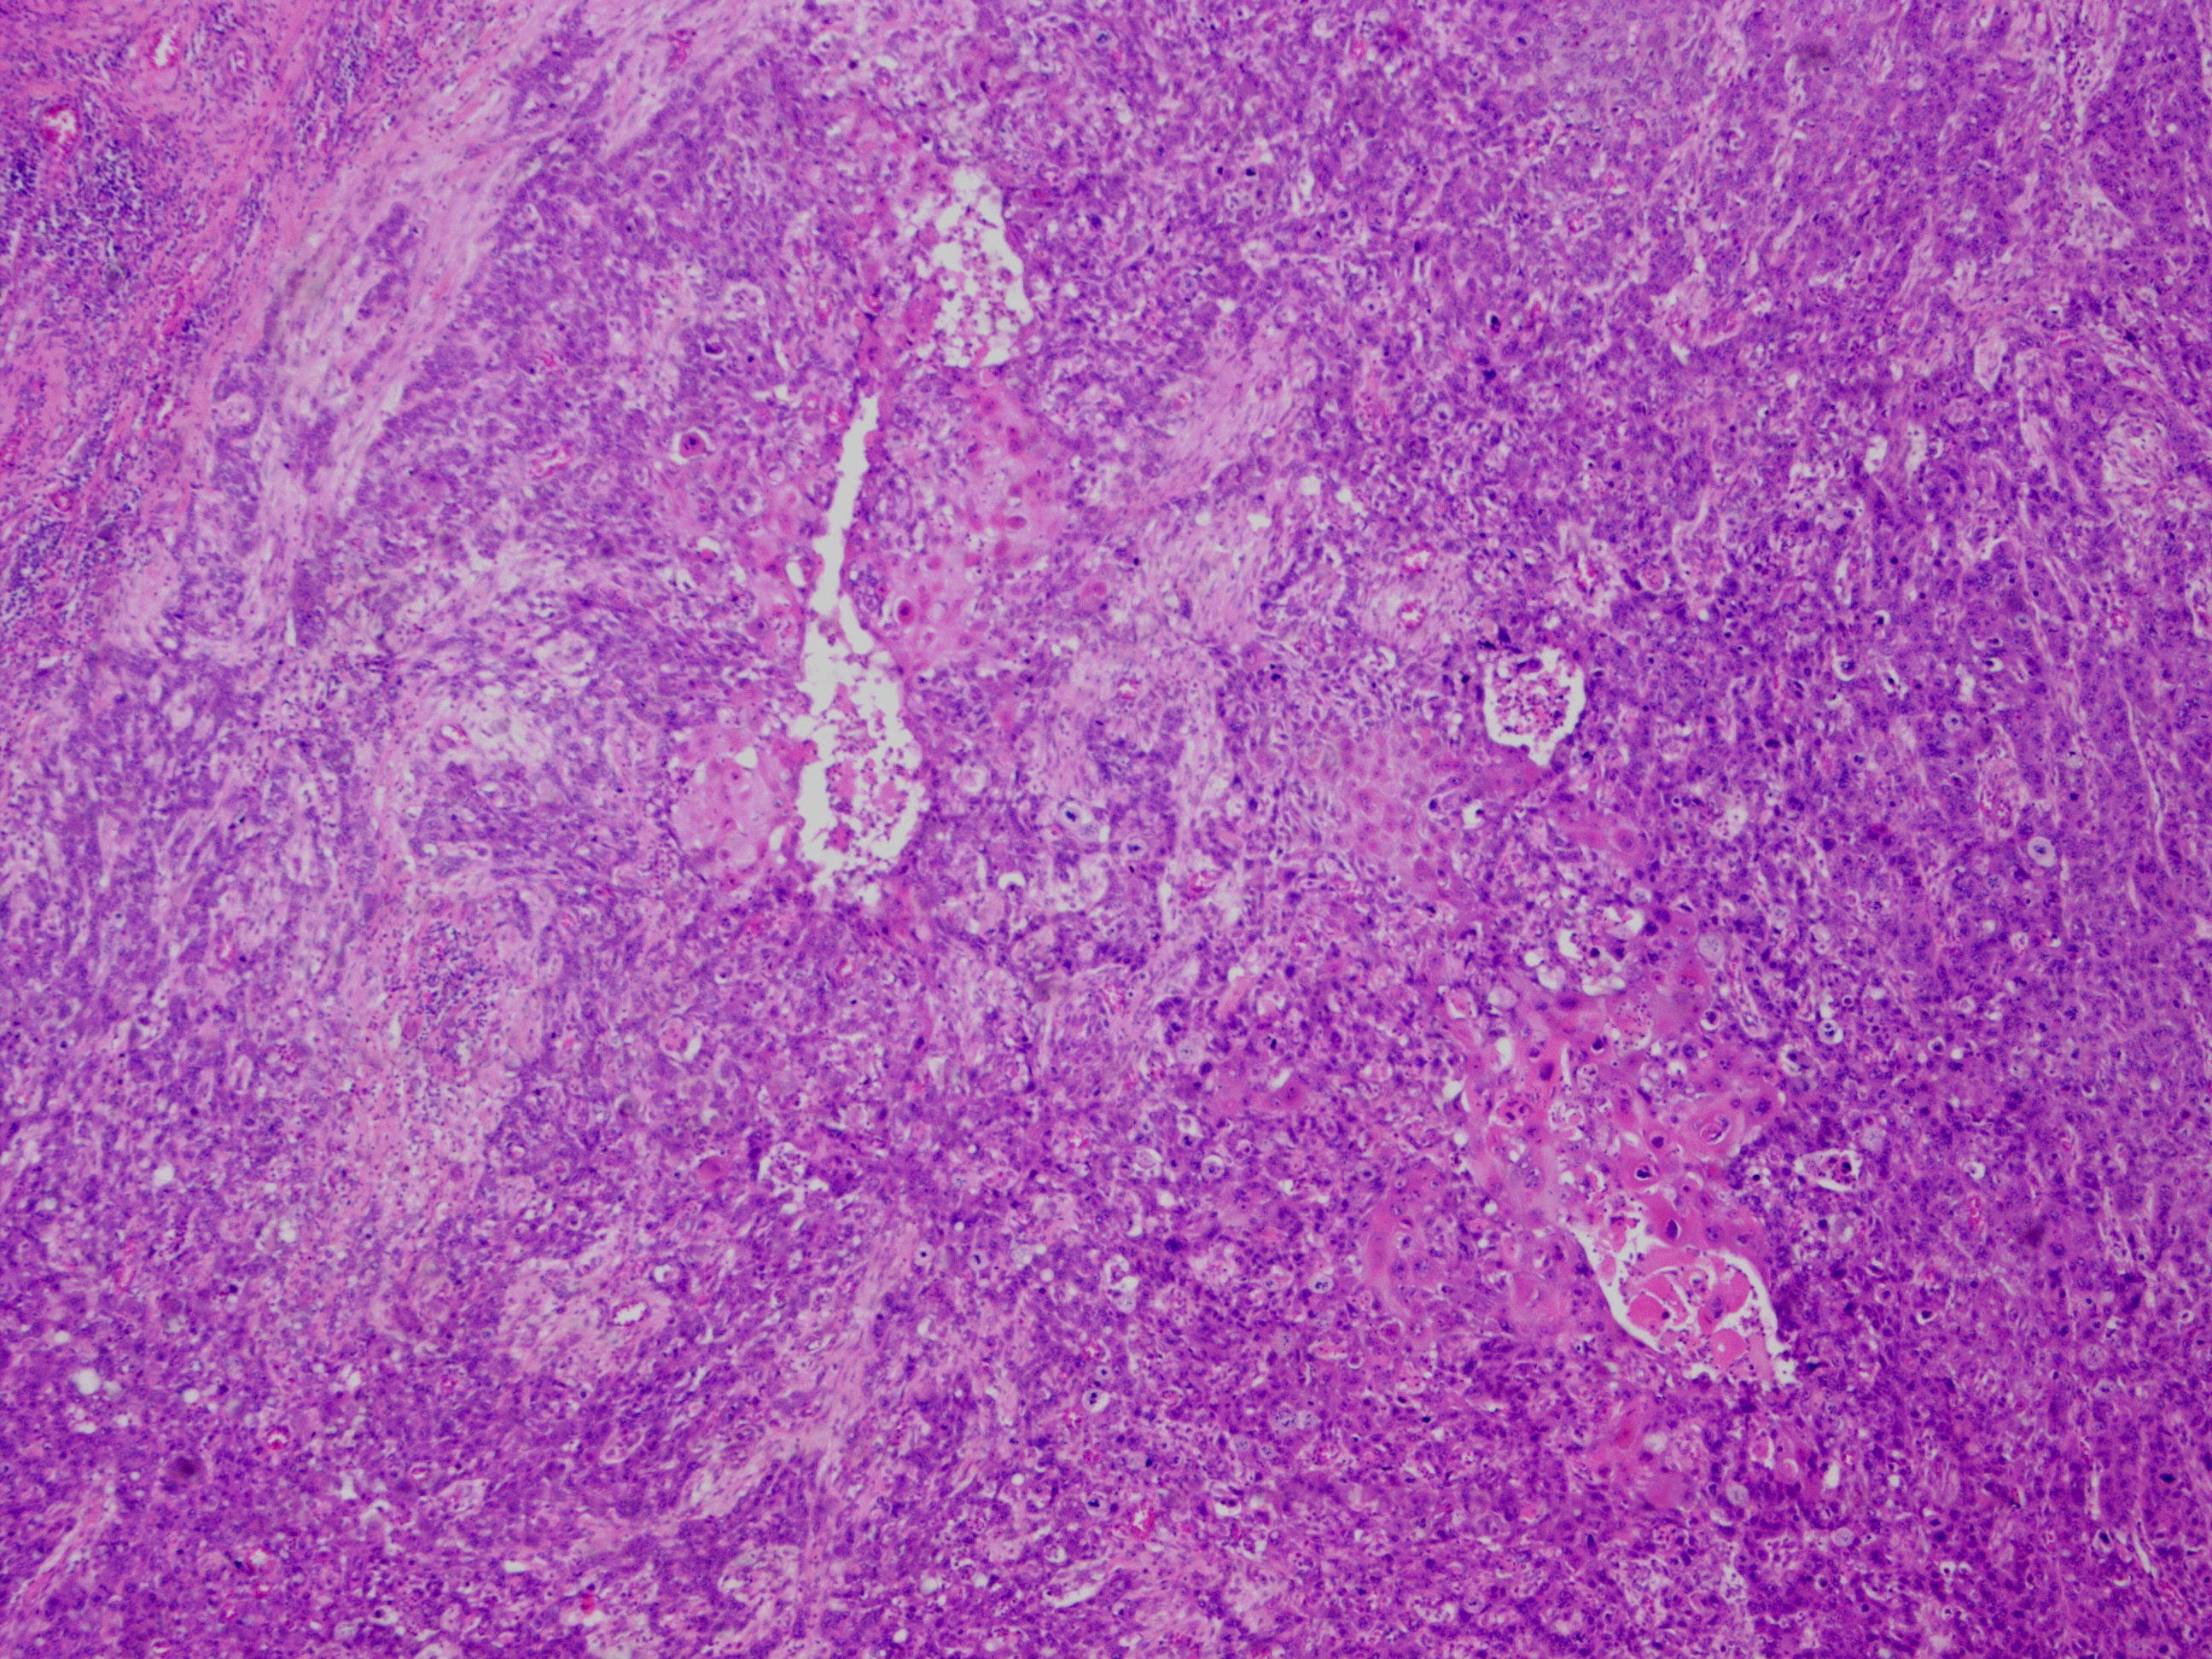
View 1: original magnification x40.
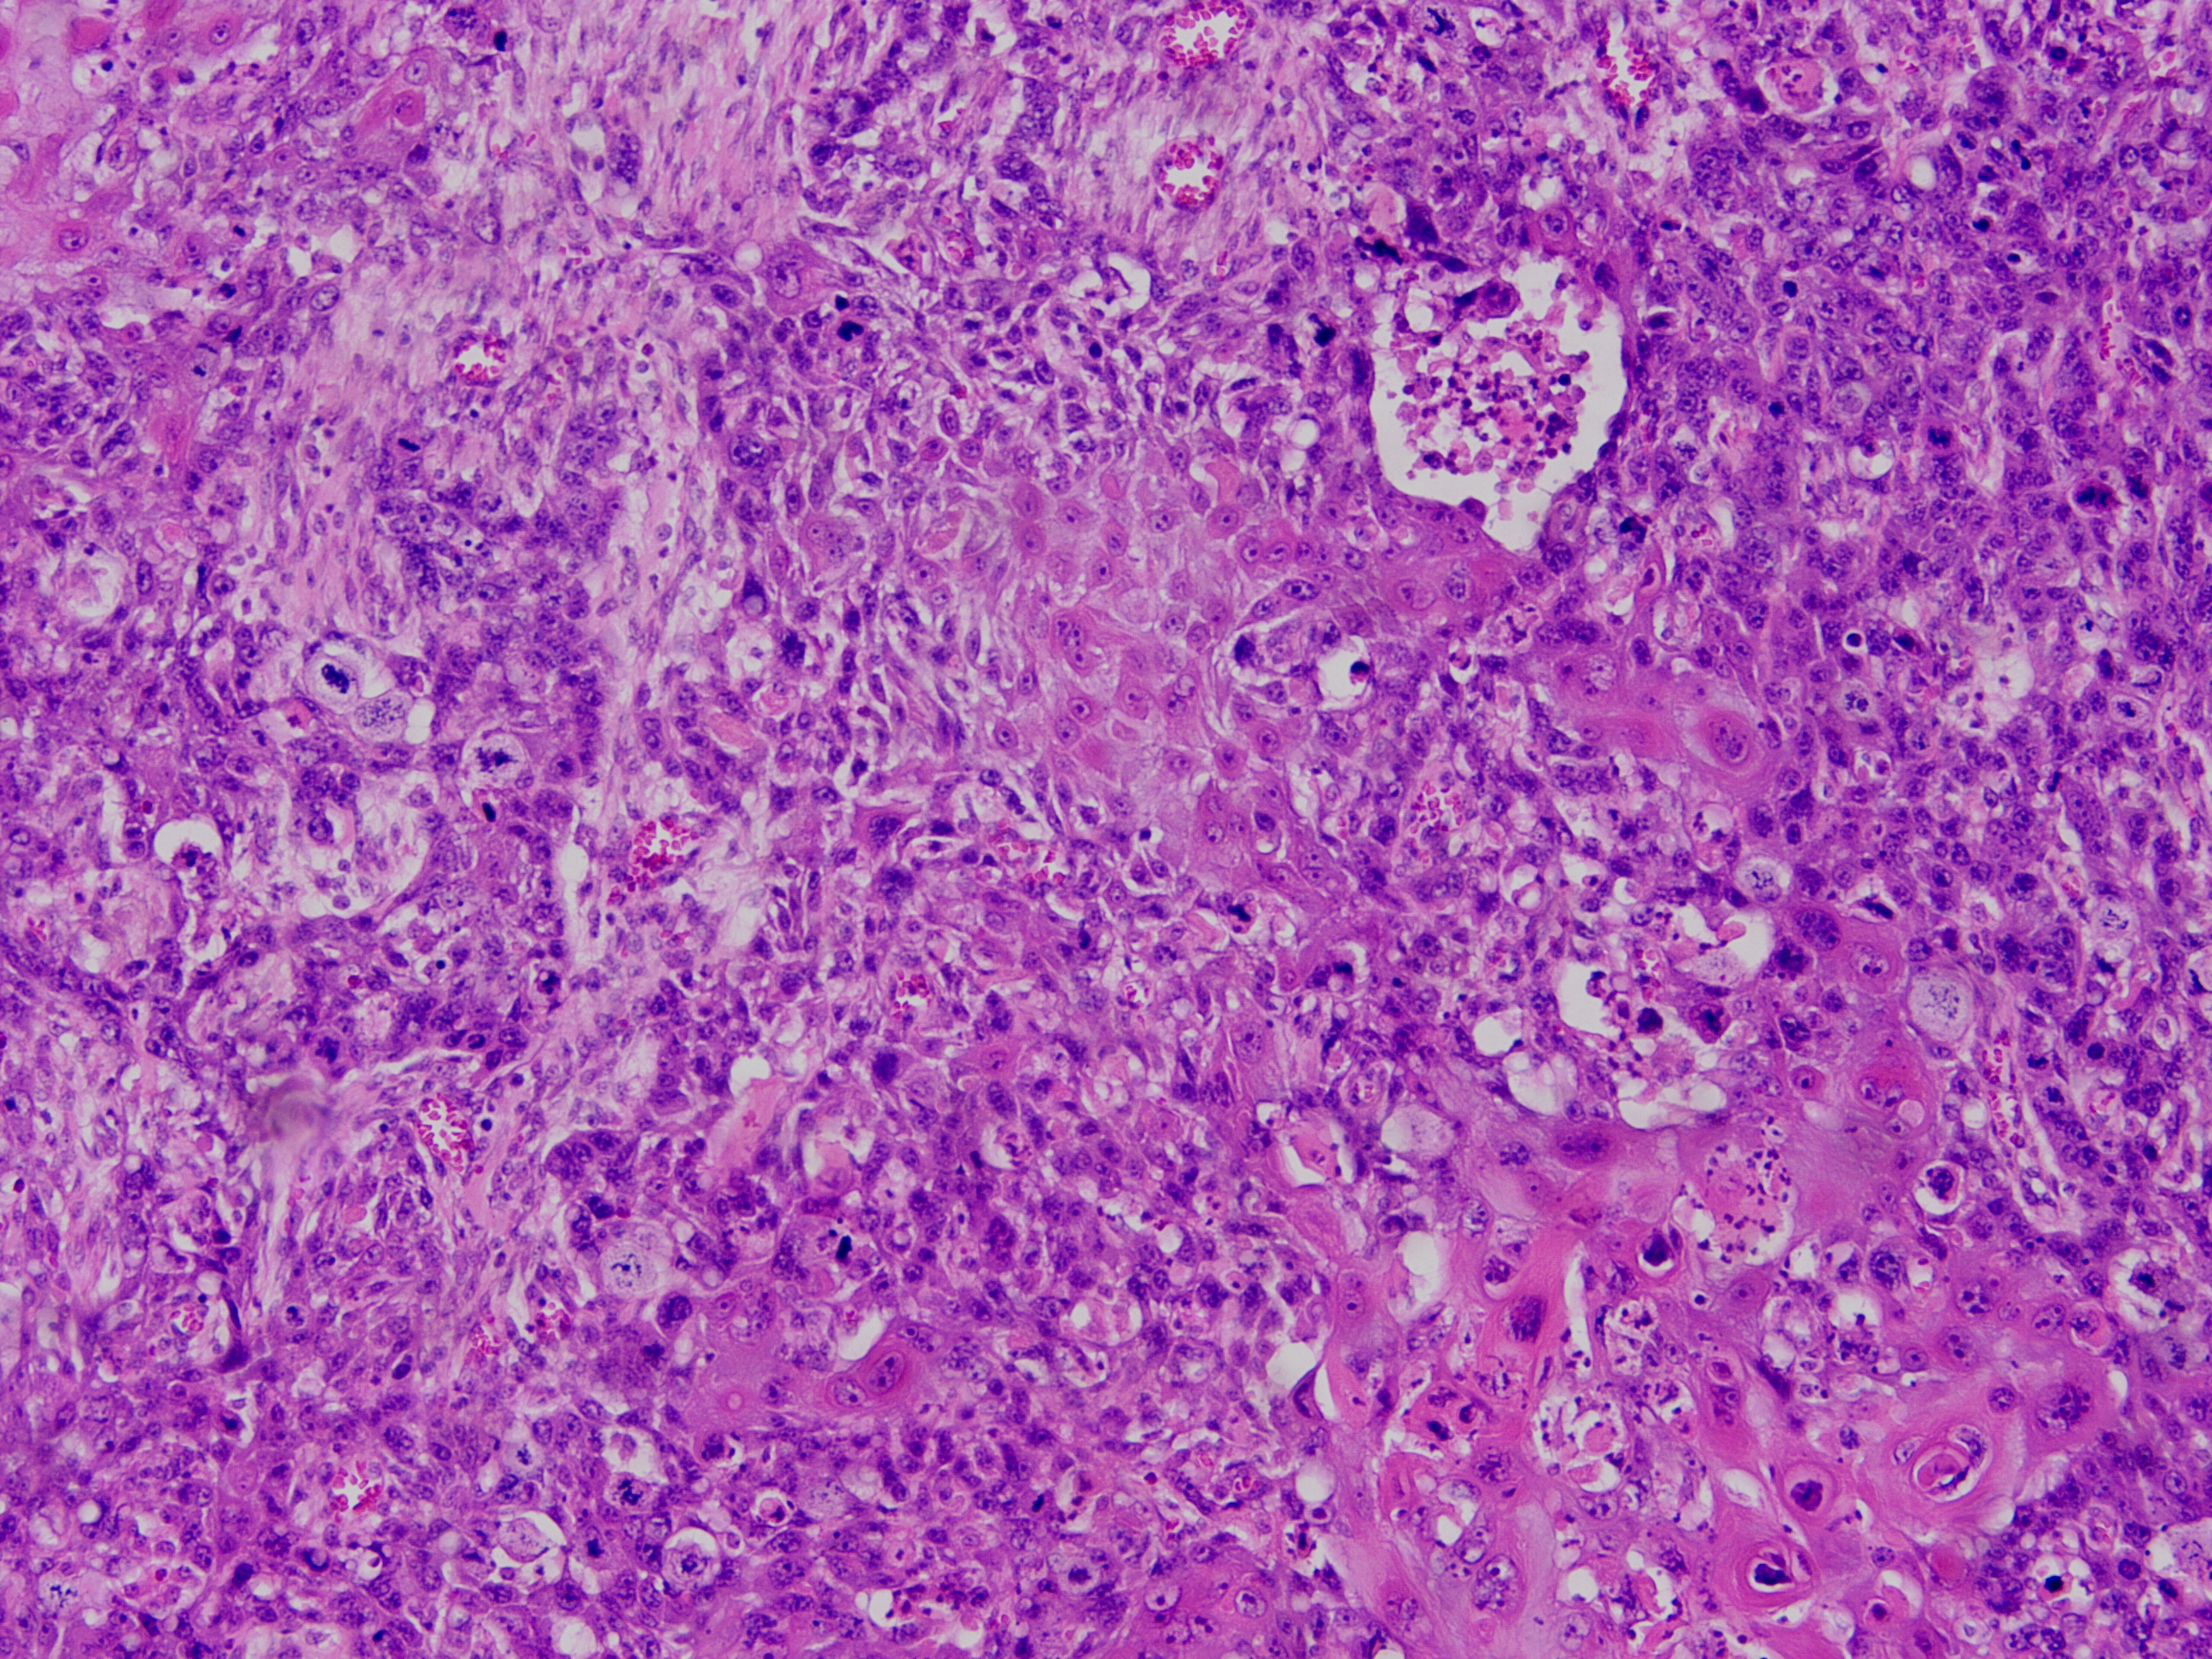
View 2: original magnification x100.
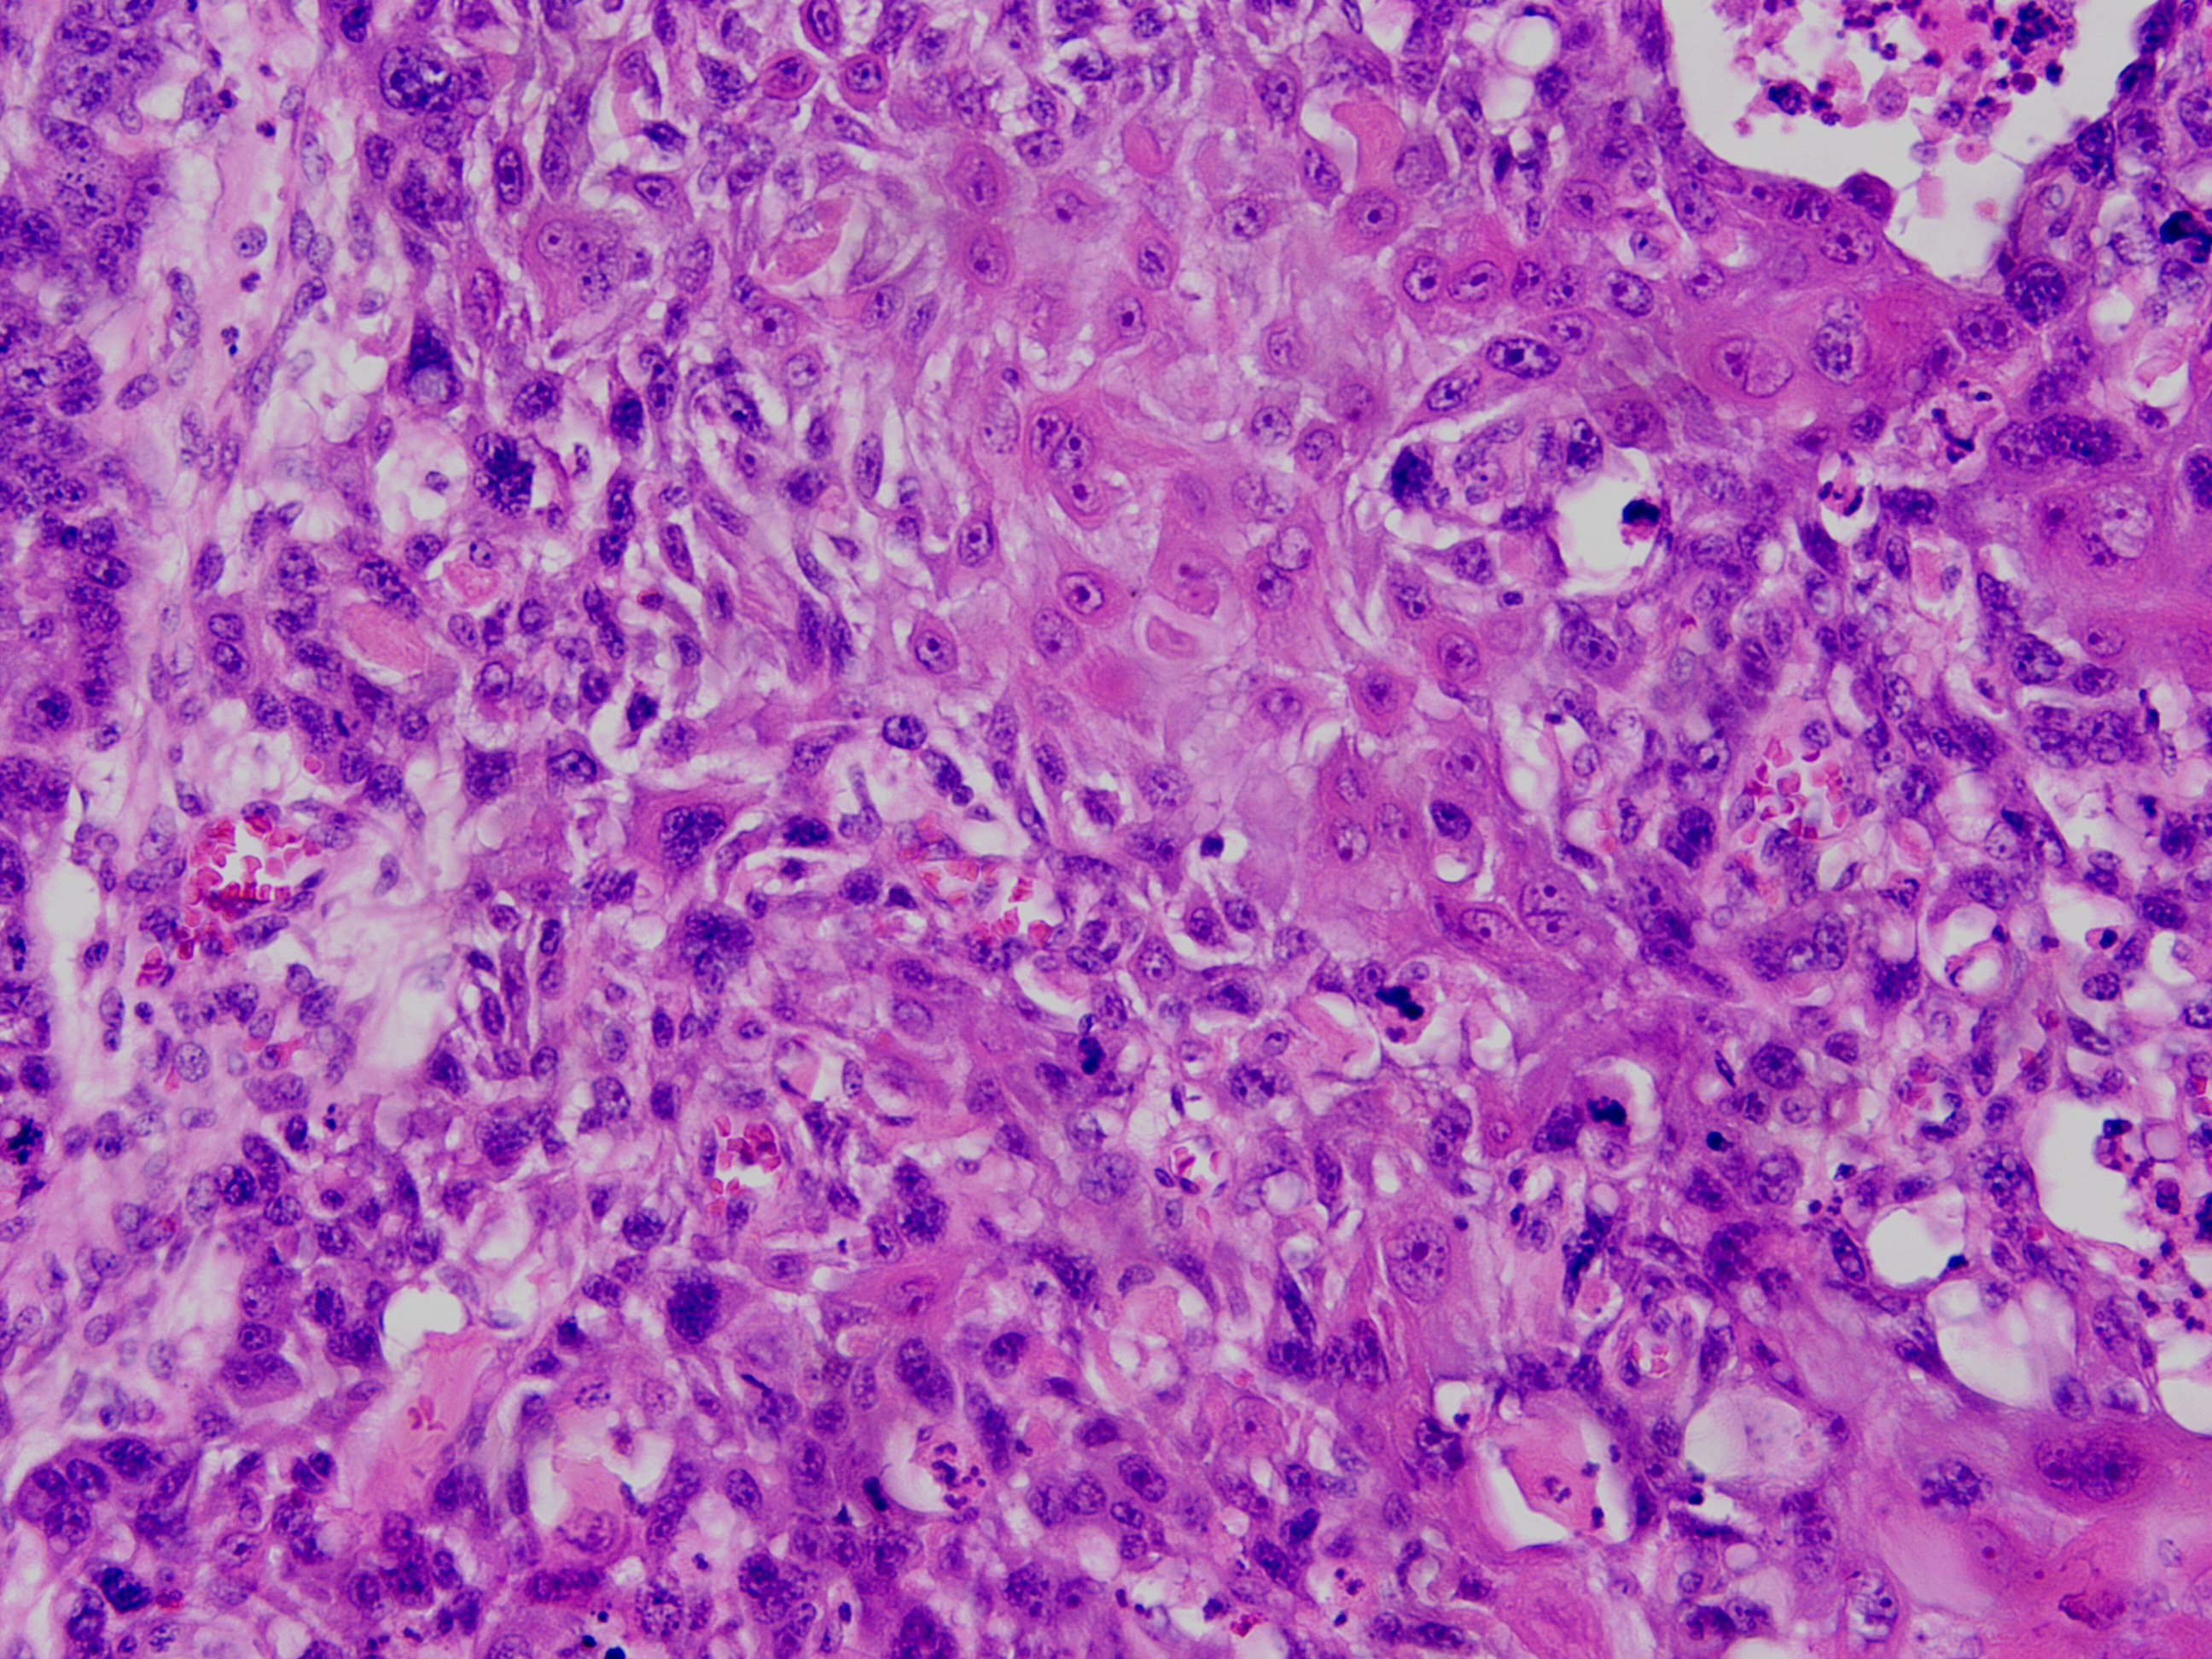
View 3: original magnification x200.
Paraffin section from the oropharynx or palate, H&E: three microscope photos from the central part of the tumor.
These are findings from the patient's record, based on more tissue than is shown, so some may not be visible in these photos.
The diagnosis is moderately differentiated squamous cell carcinoma. The record notes perineural invasion and lymph node metastasis. The record shows no intravascular tumor emboli. The surgical margin was recorded as negative.